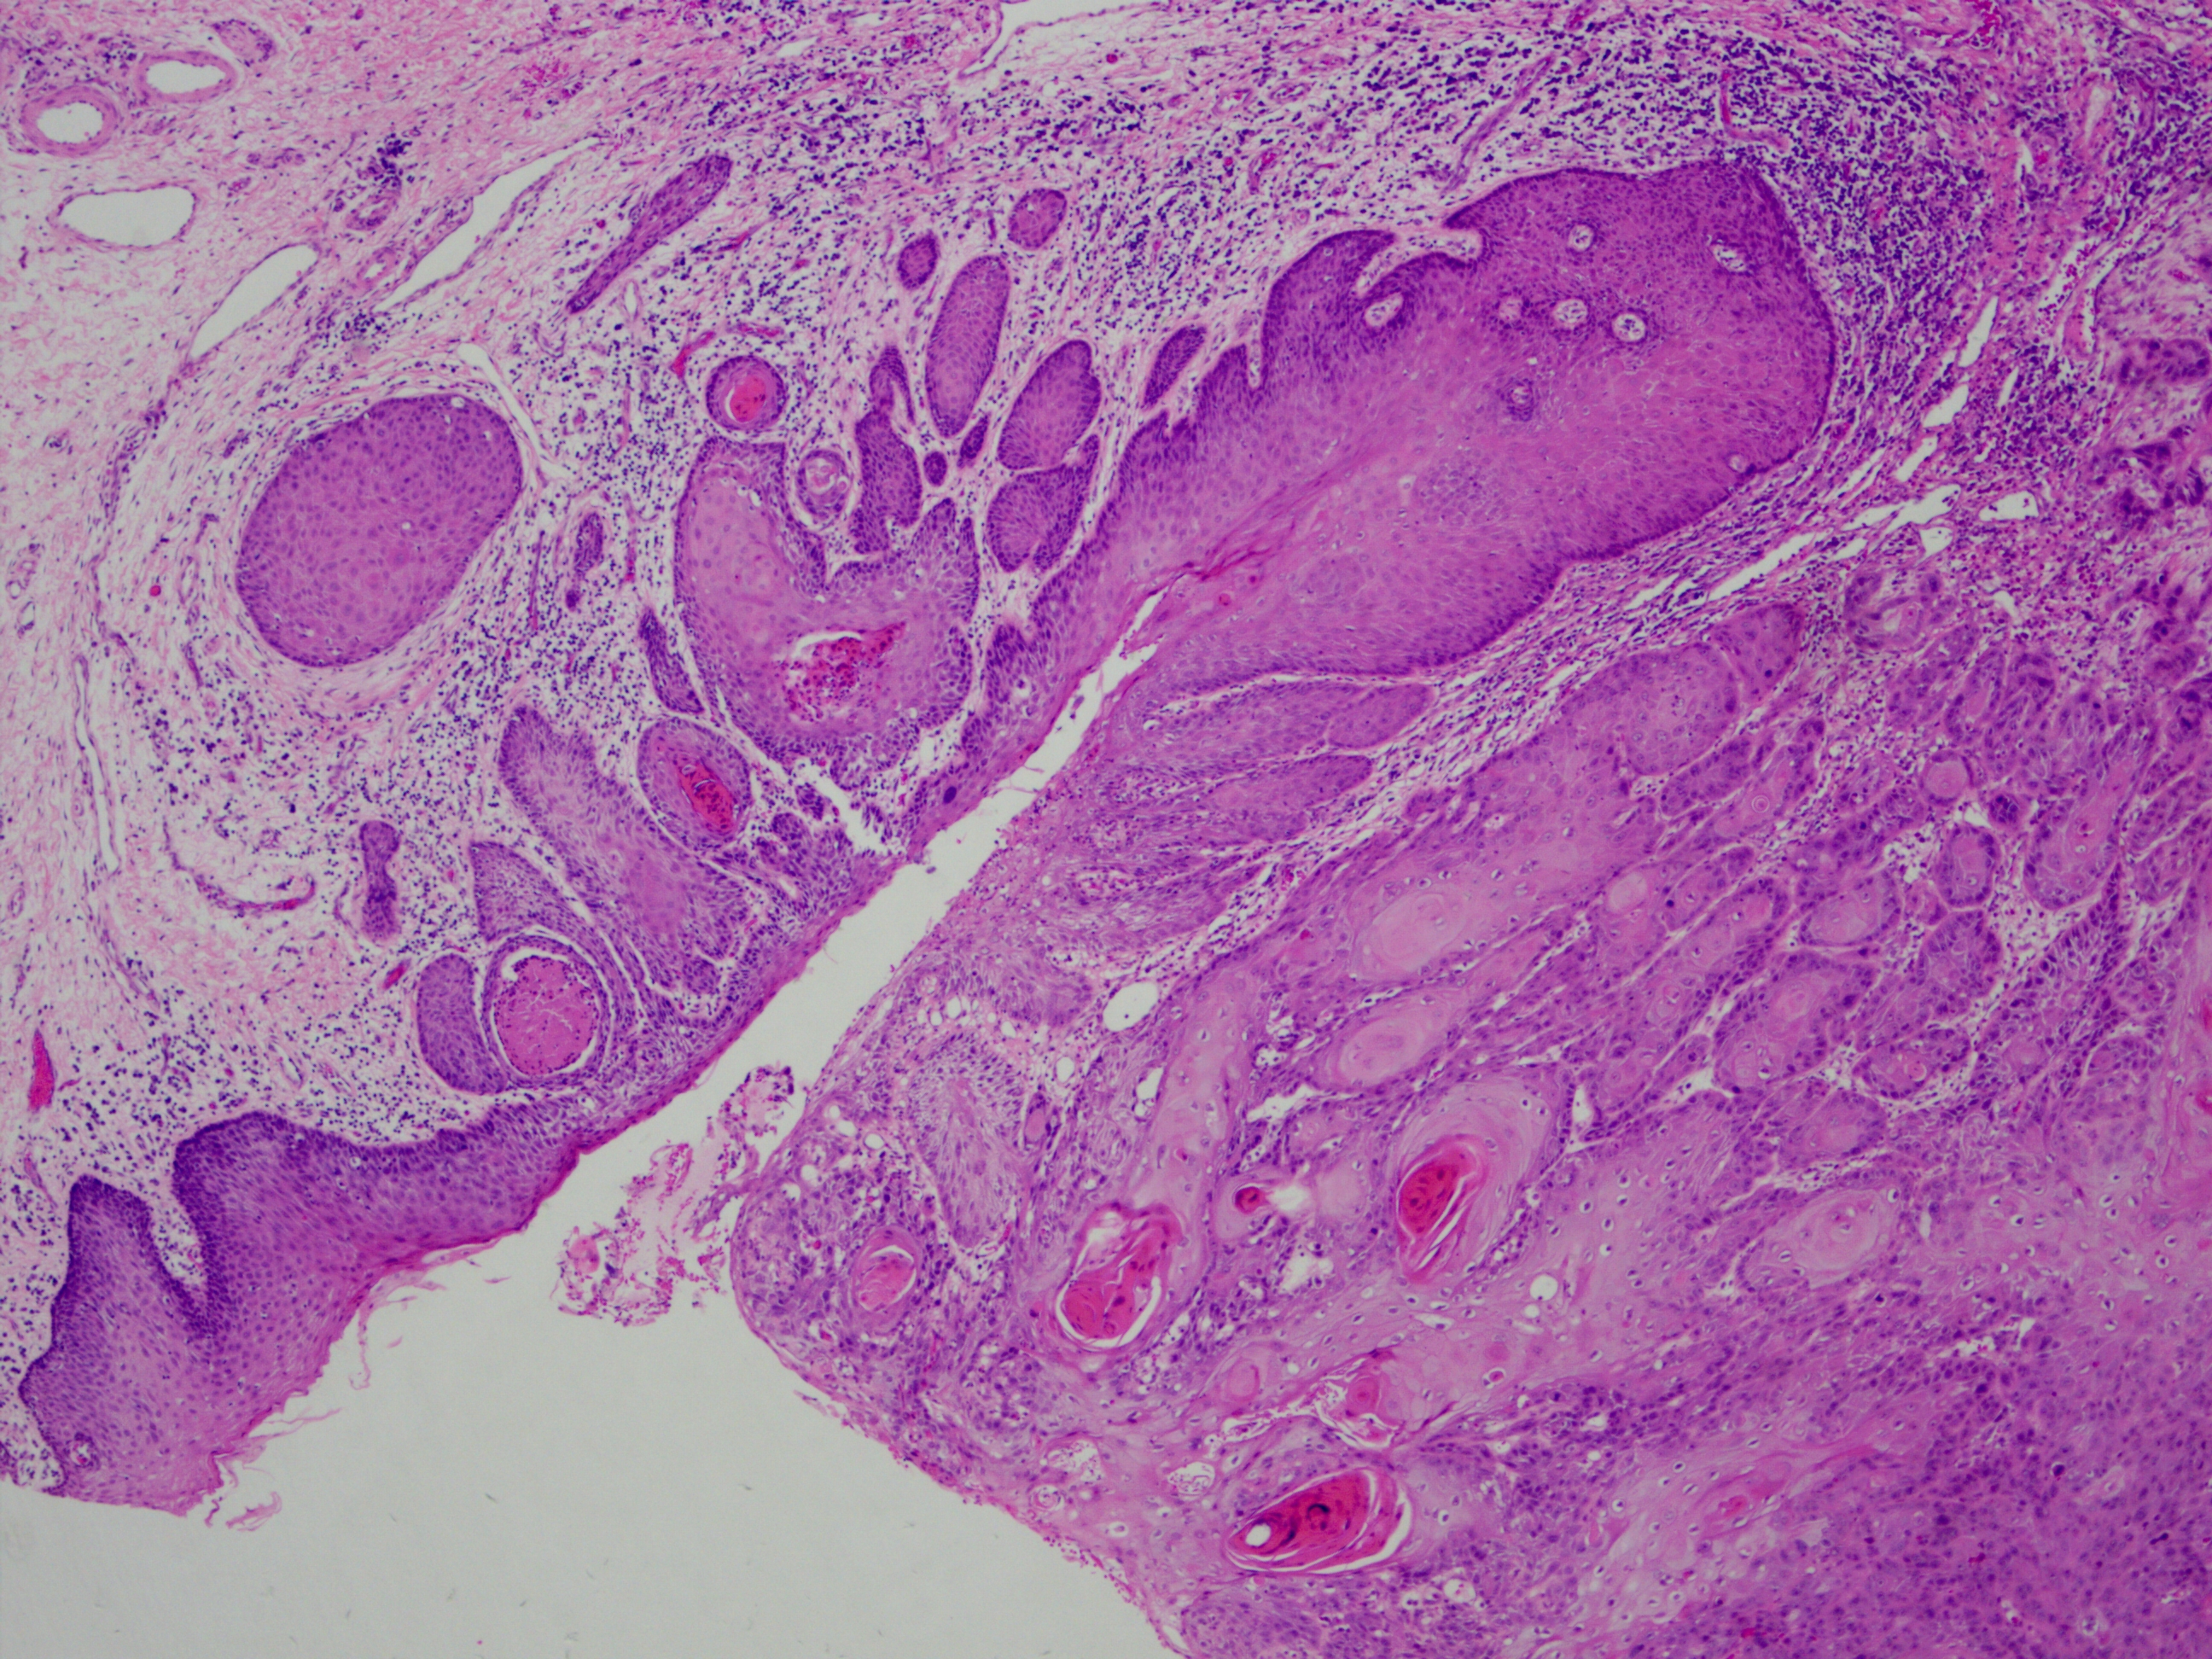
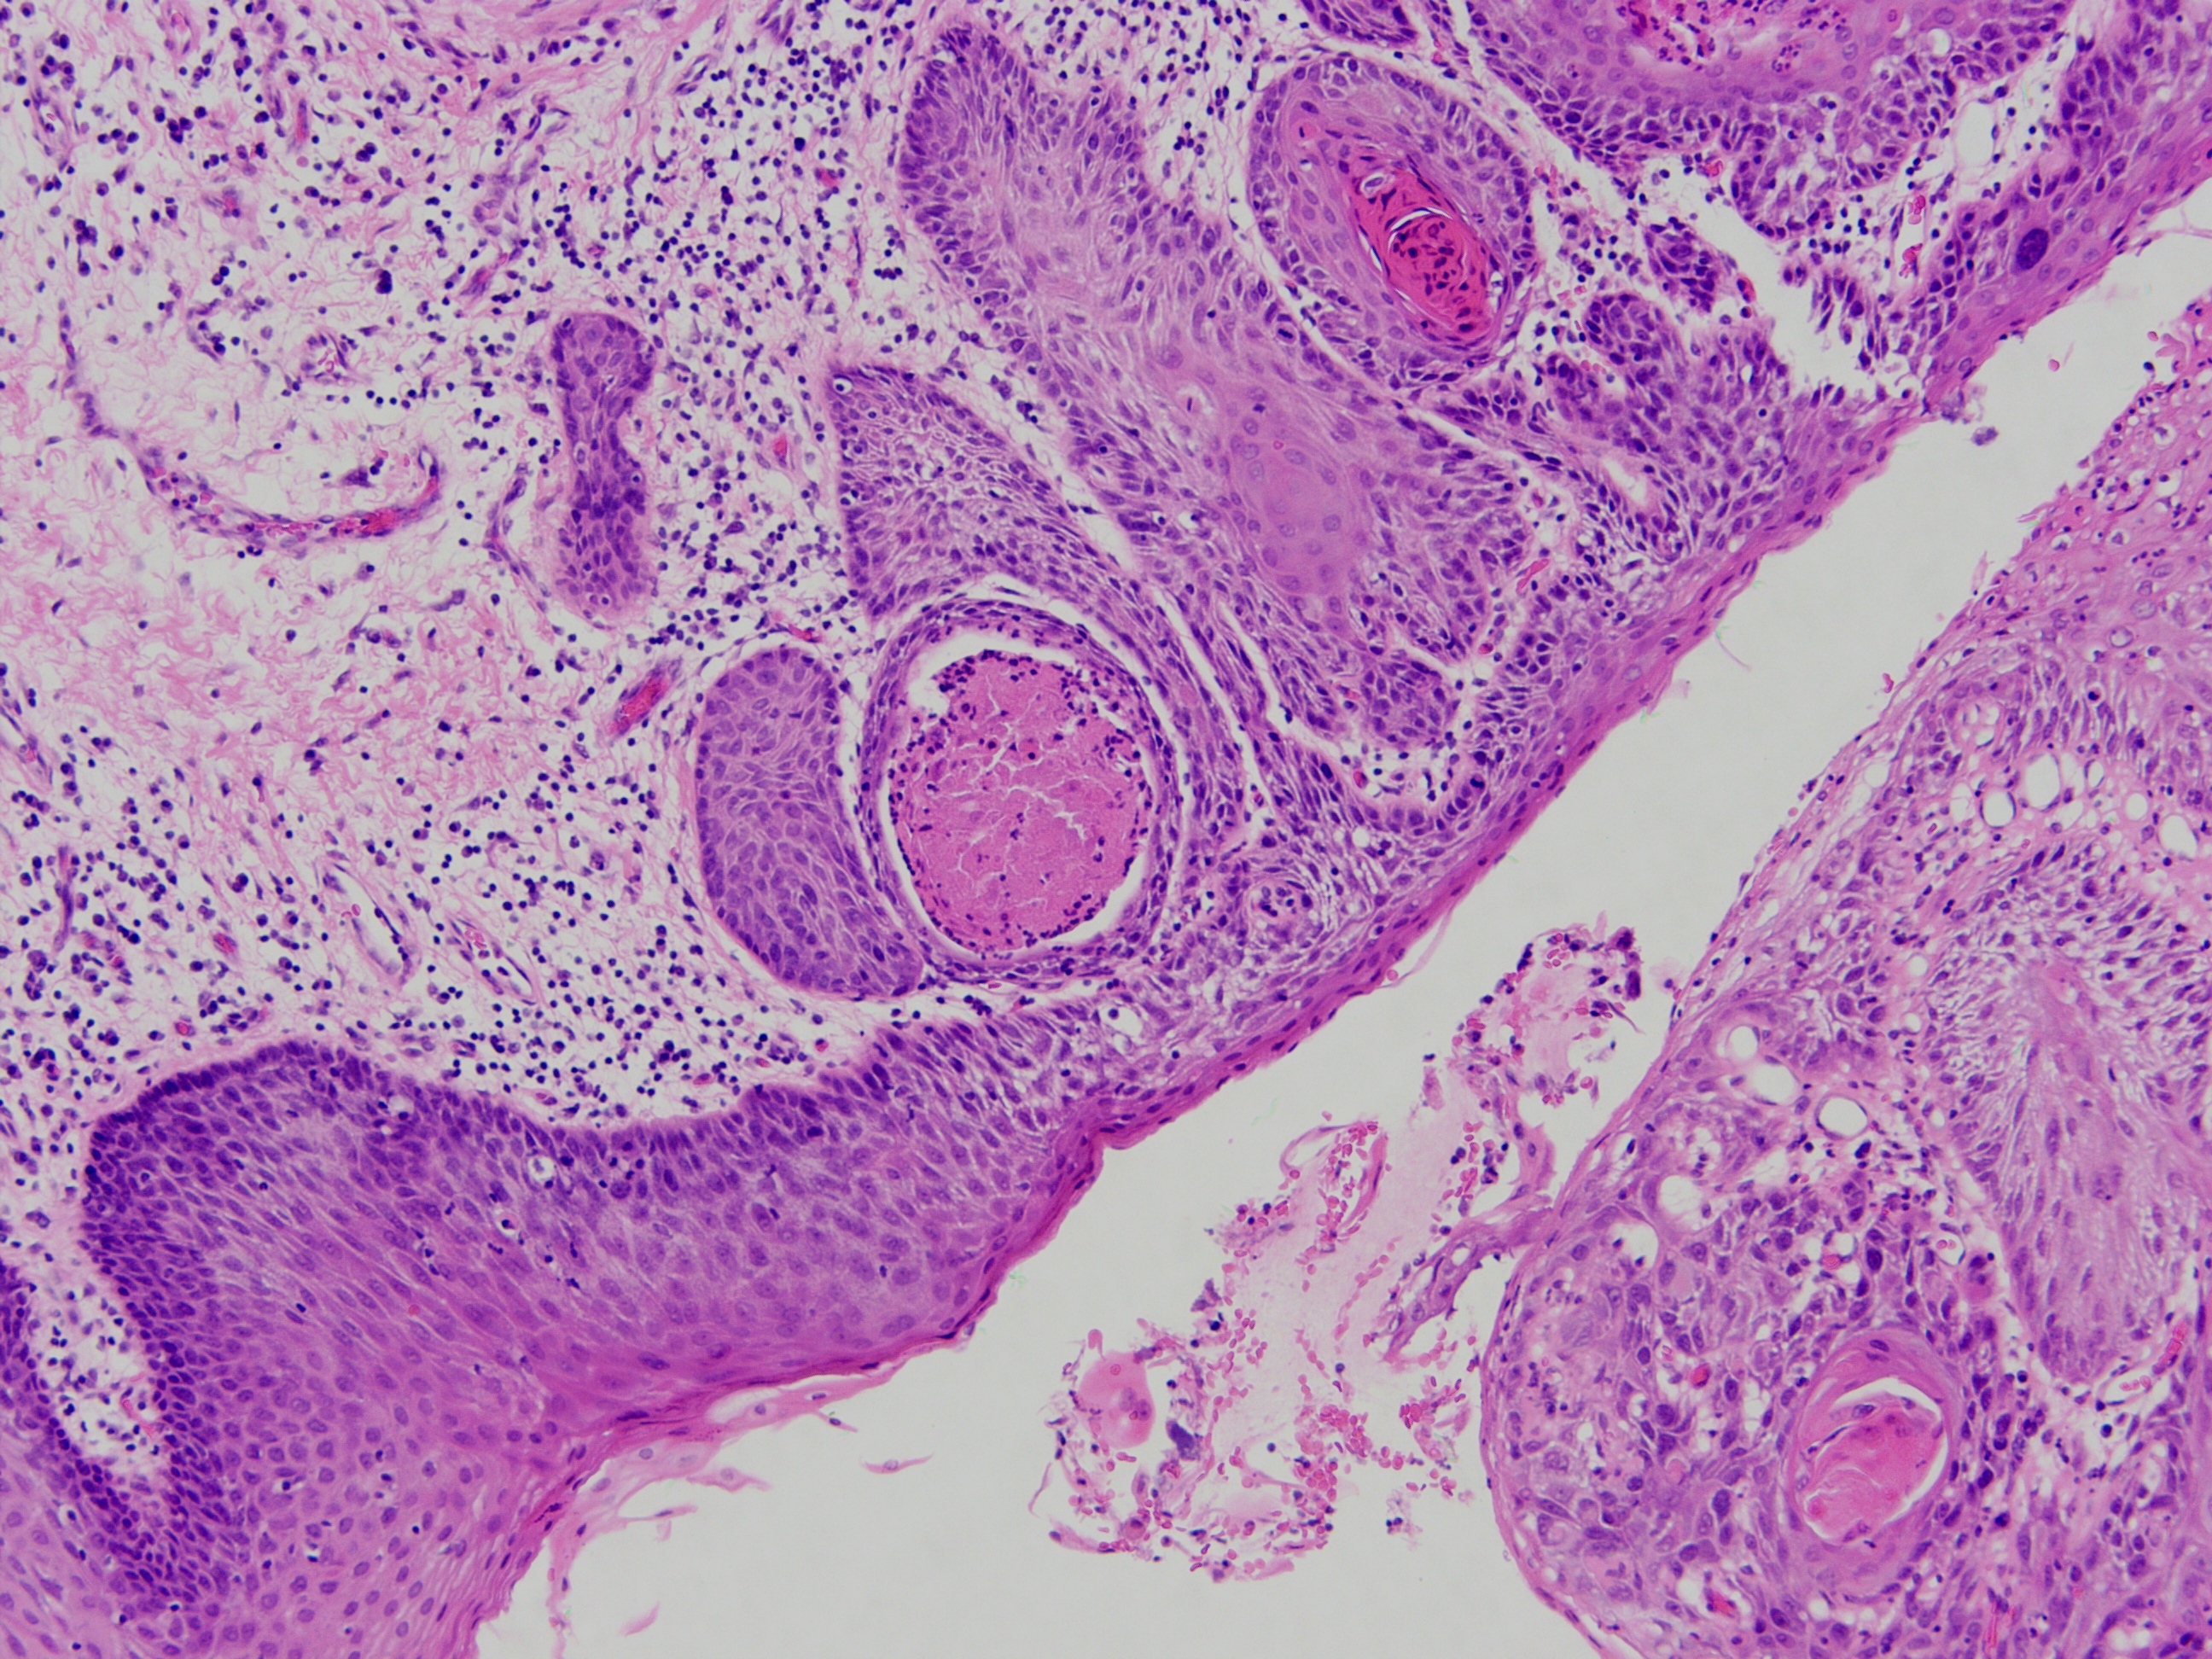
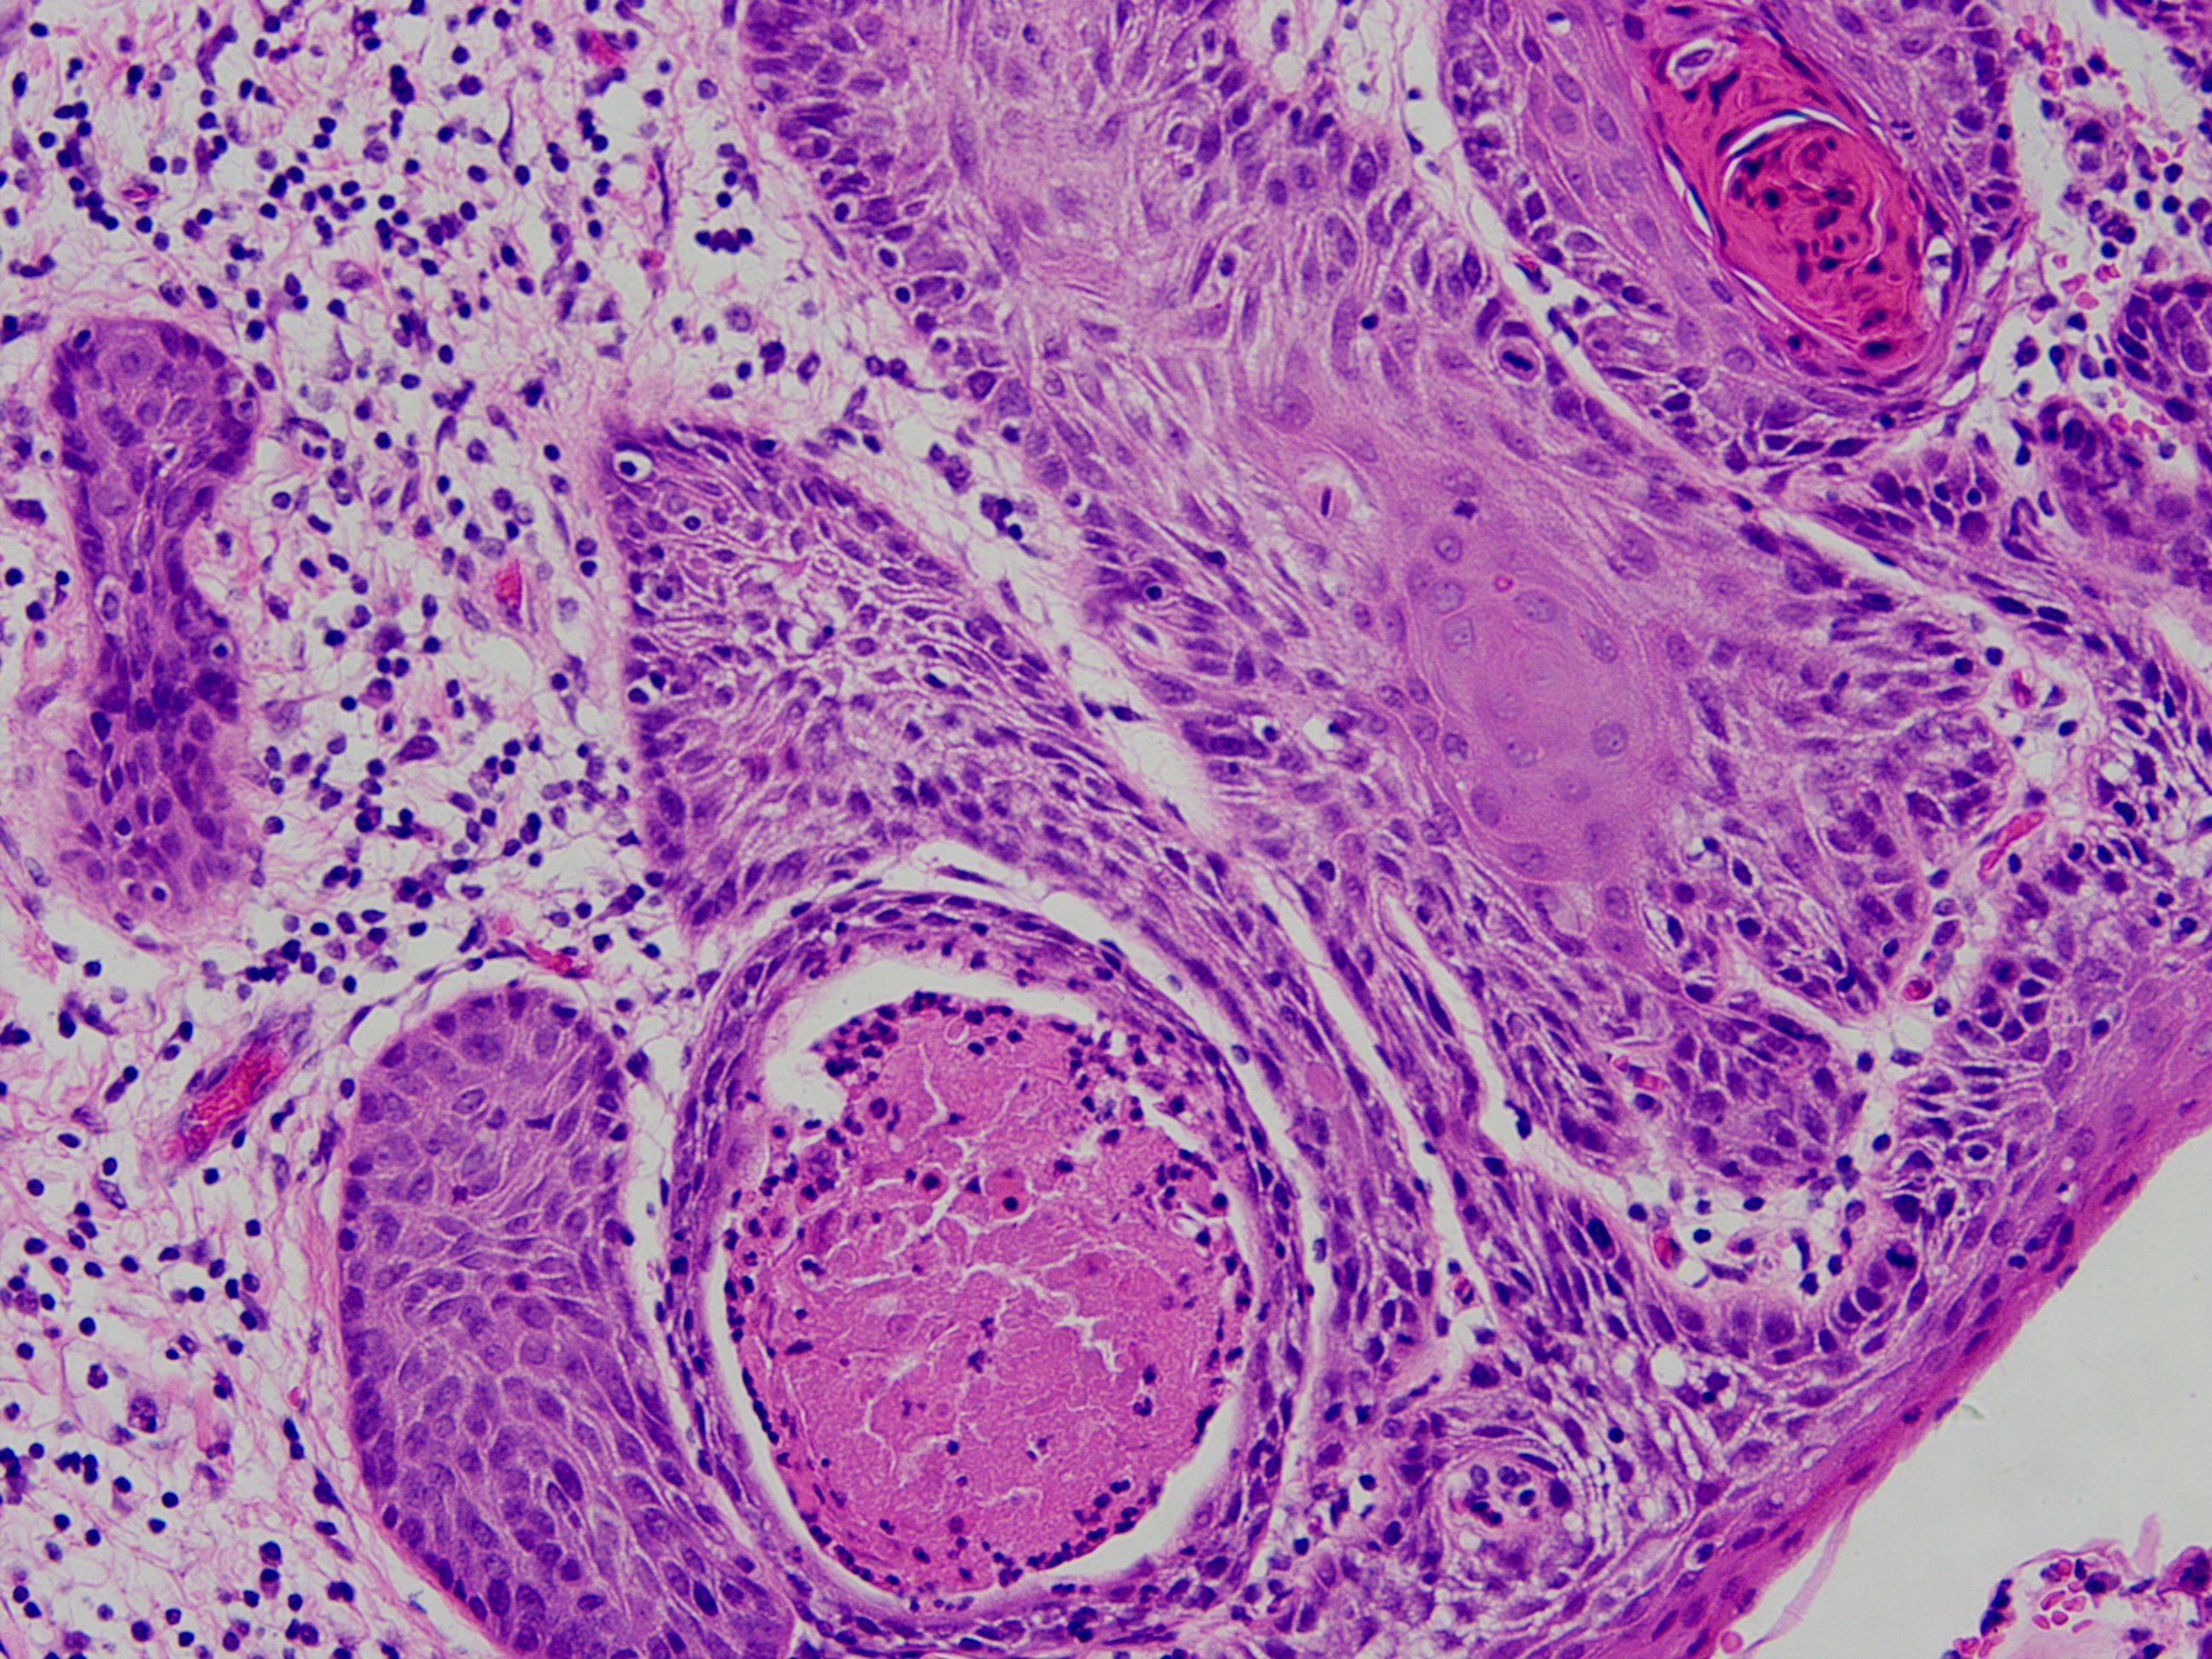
Light microscopy, hematoxylin and eosin stain, tissue from the tongue. In view is the tumor at ×40, ×100 and ×200, in that order.
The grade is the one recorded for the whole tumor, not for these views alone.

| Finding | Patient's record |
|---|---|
| Diagnosis | oral squamous cell carcinoma |
| Differentiation | well differentiated |